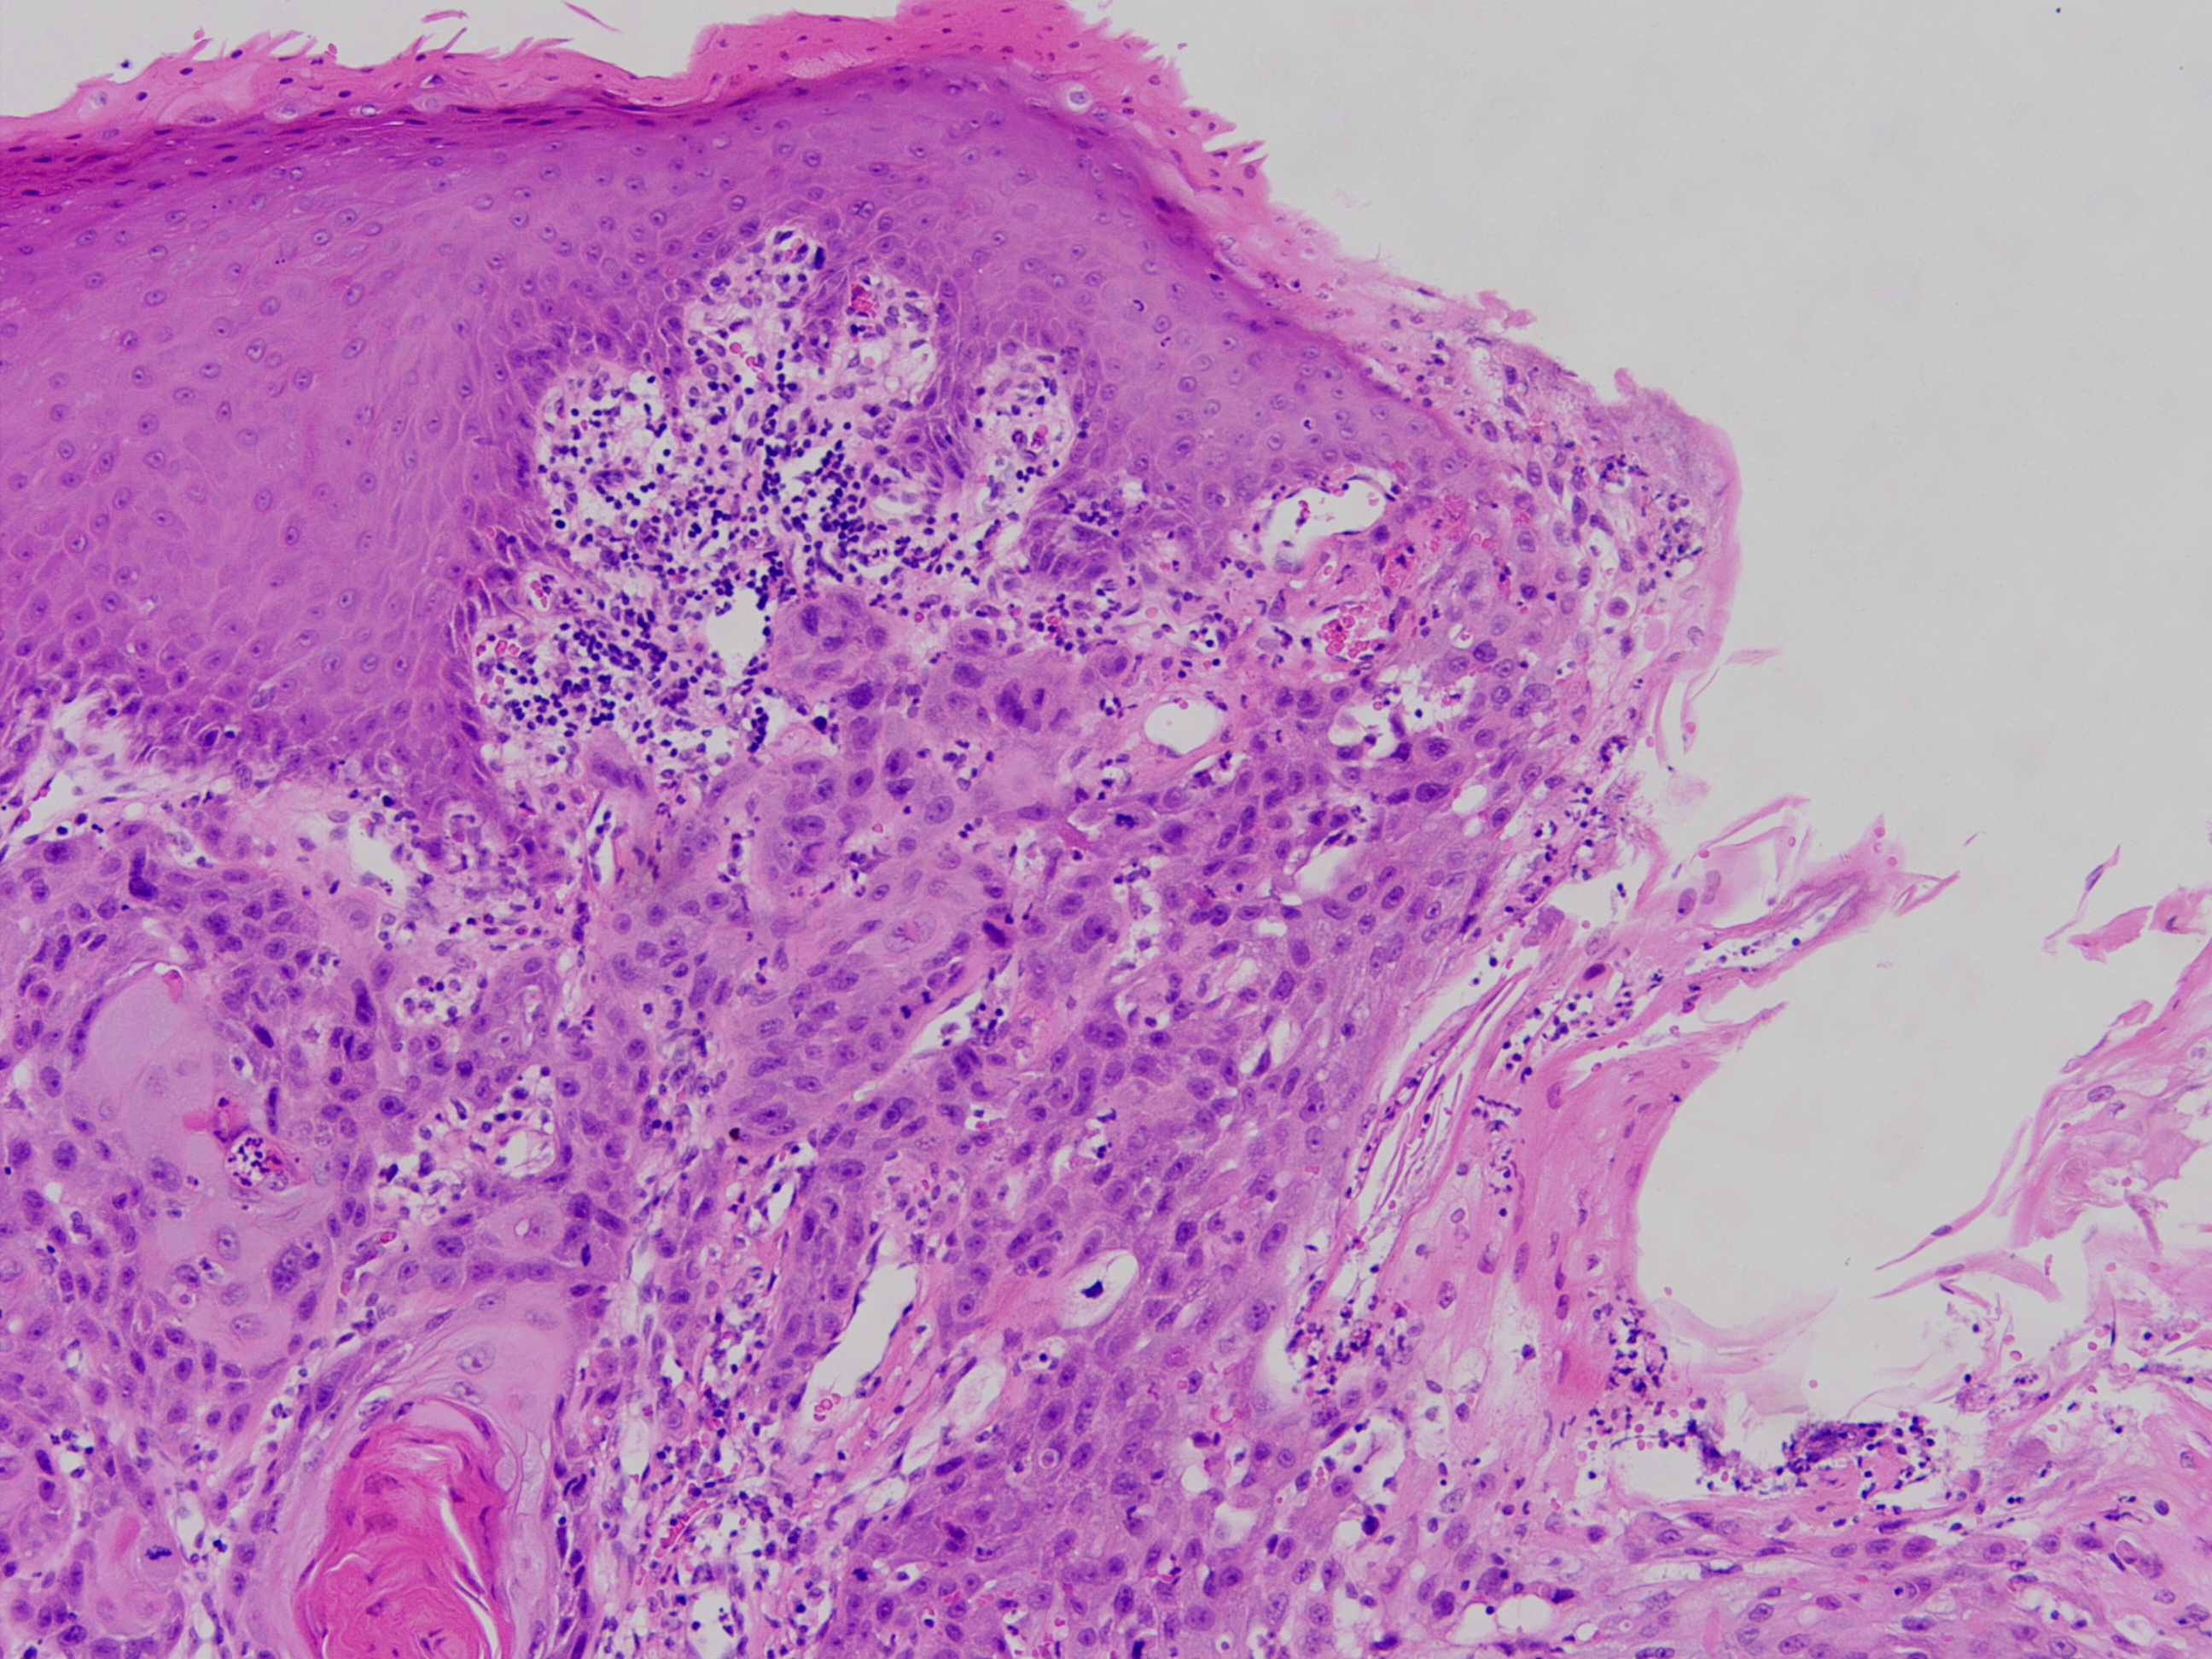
Above: original magnification ×100.
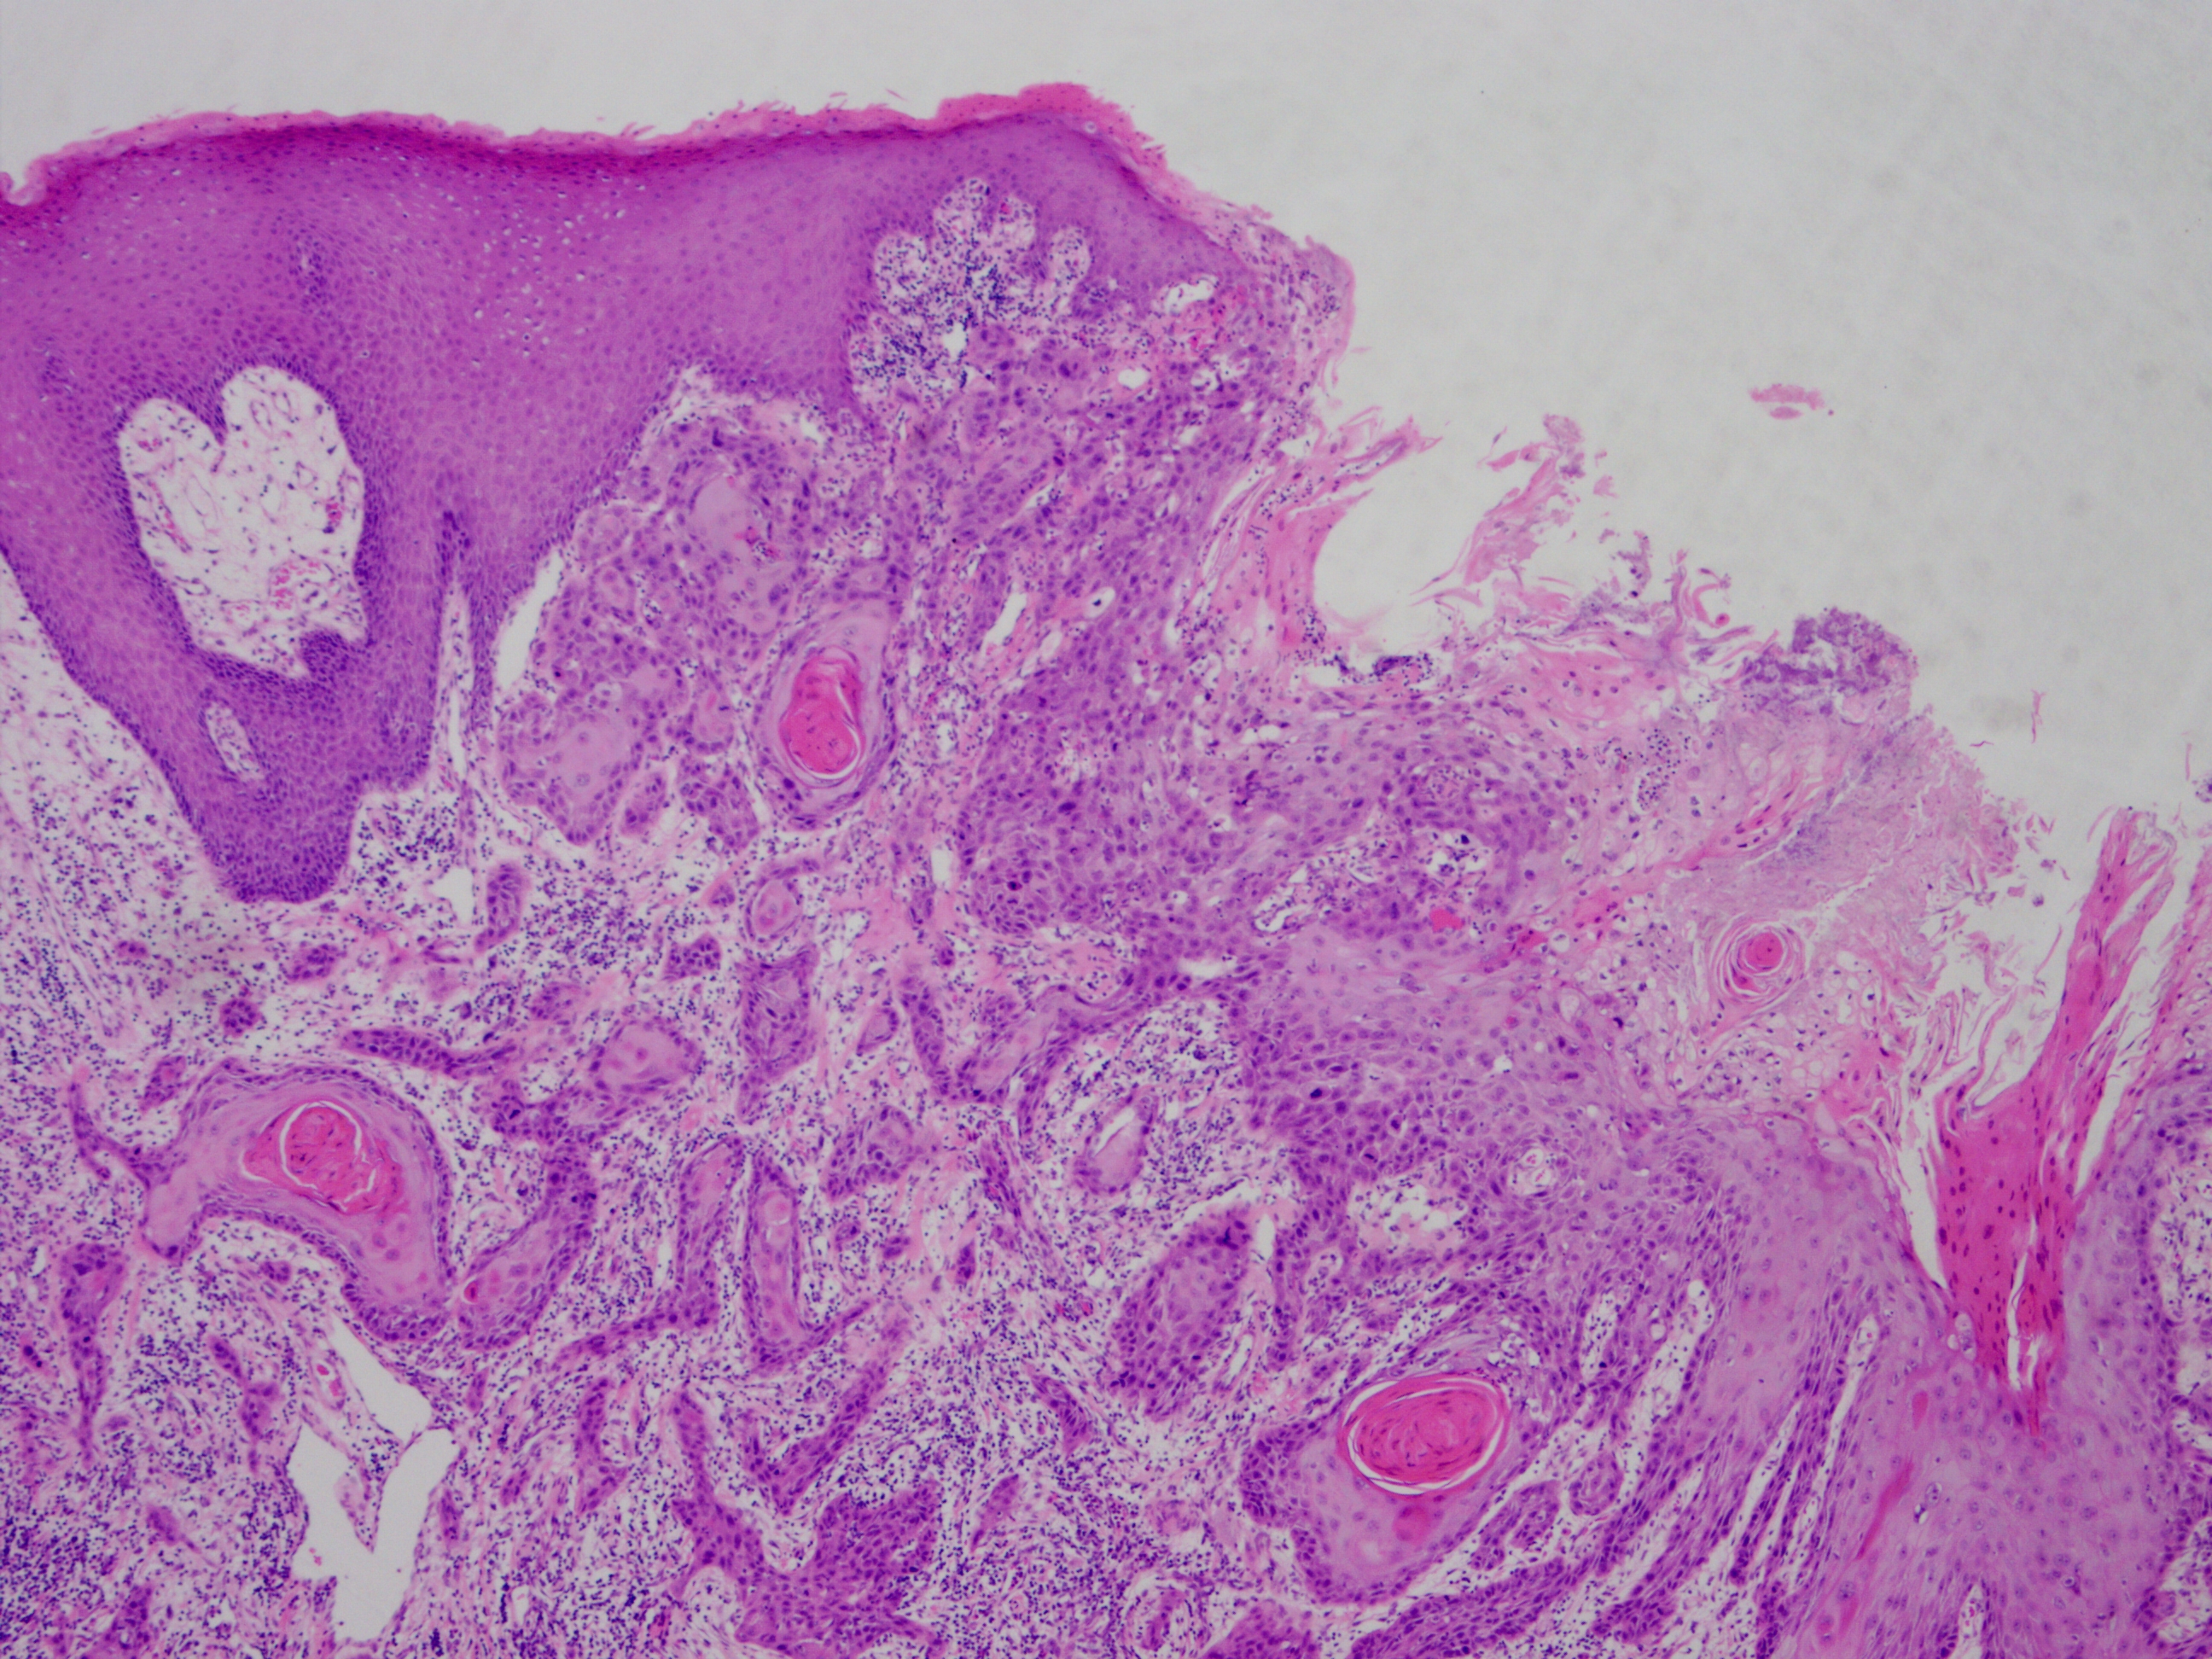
Above: original magnification ×40.
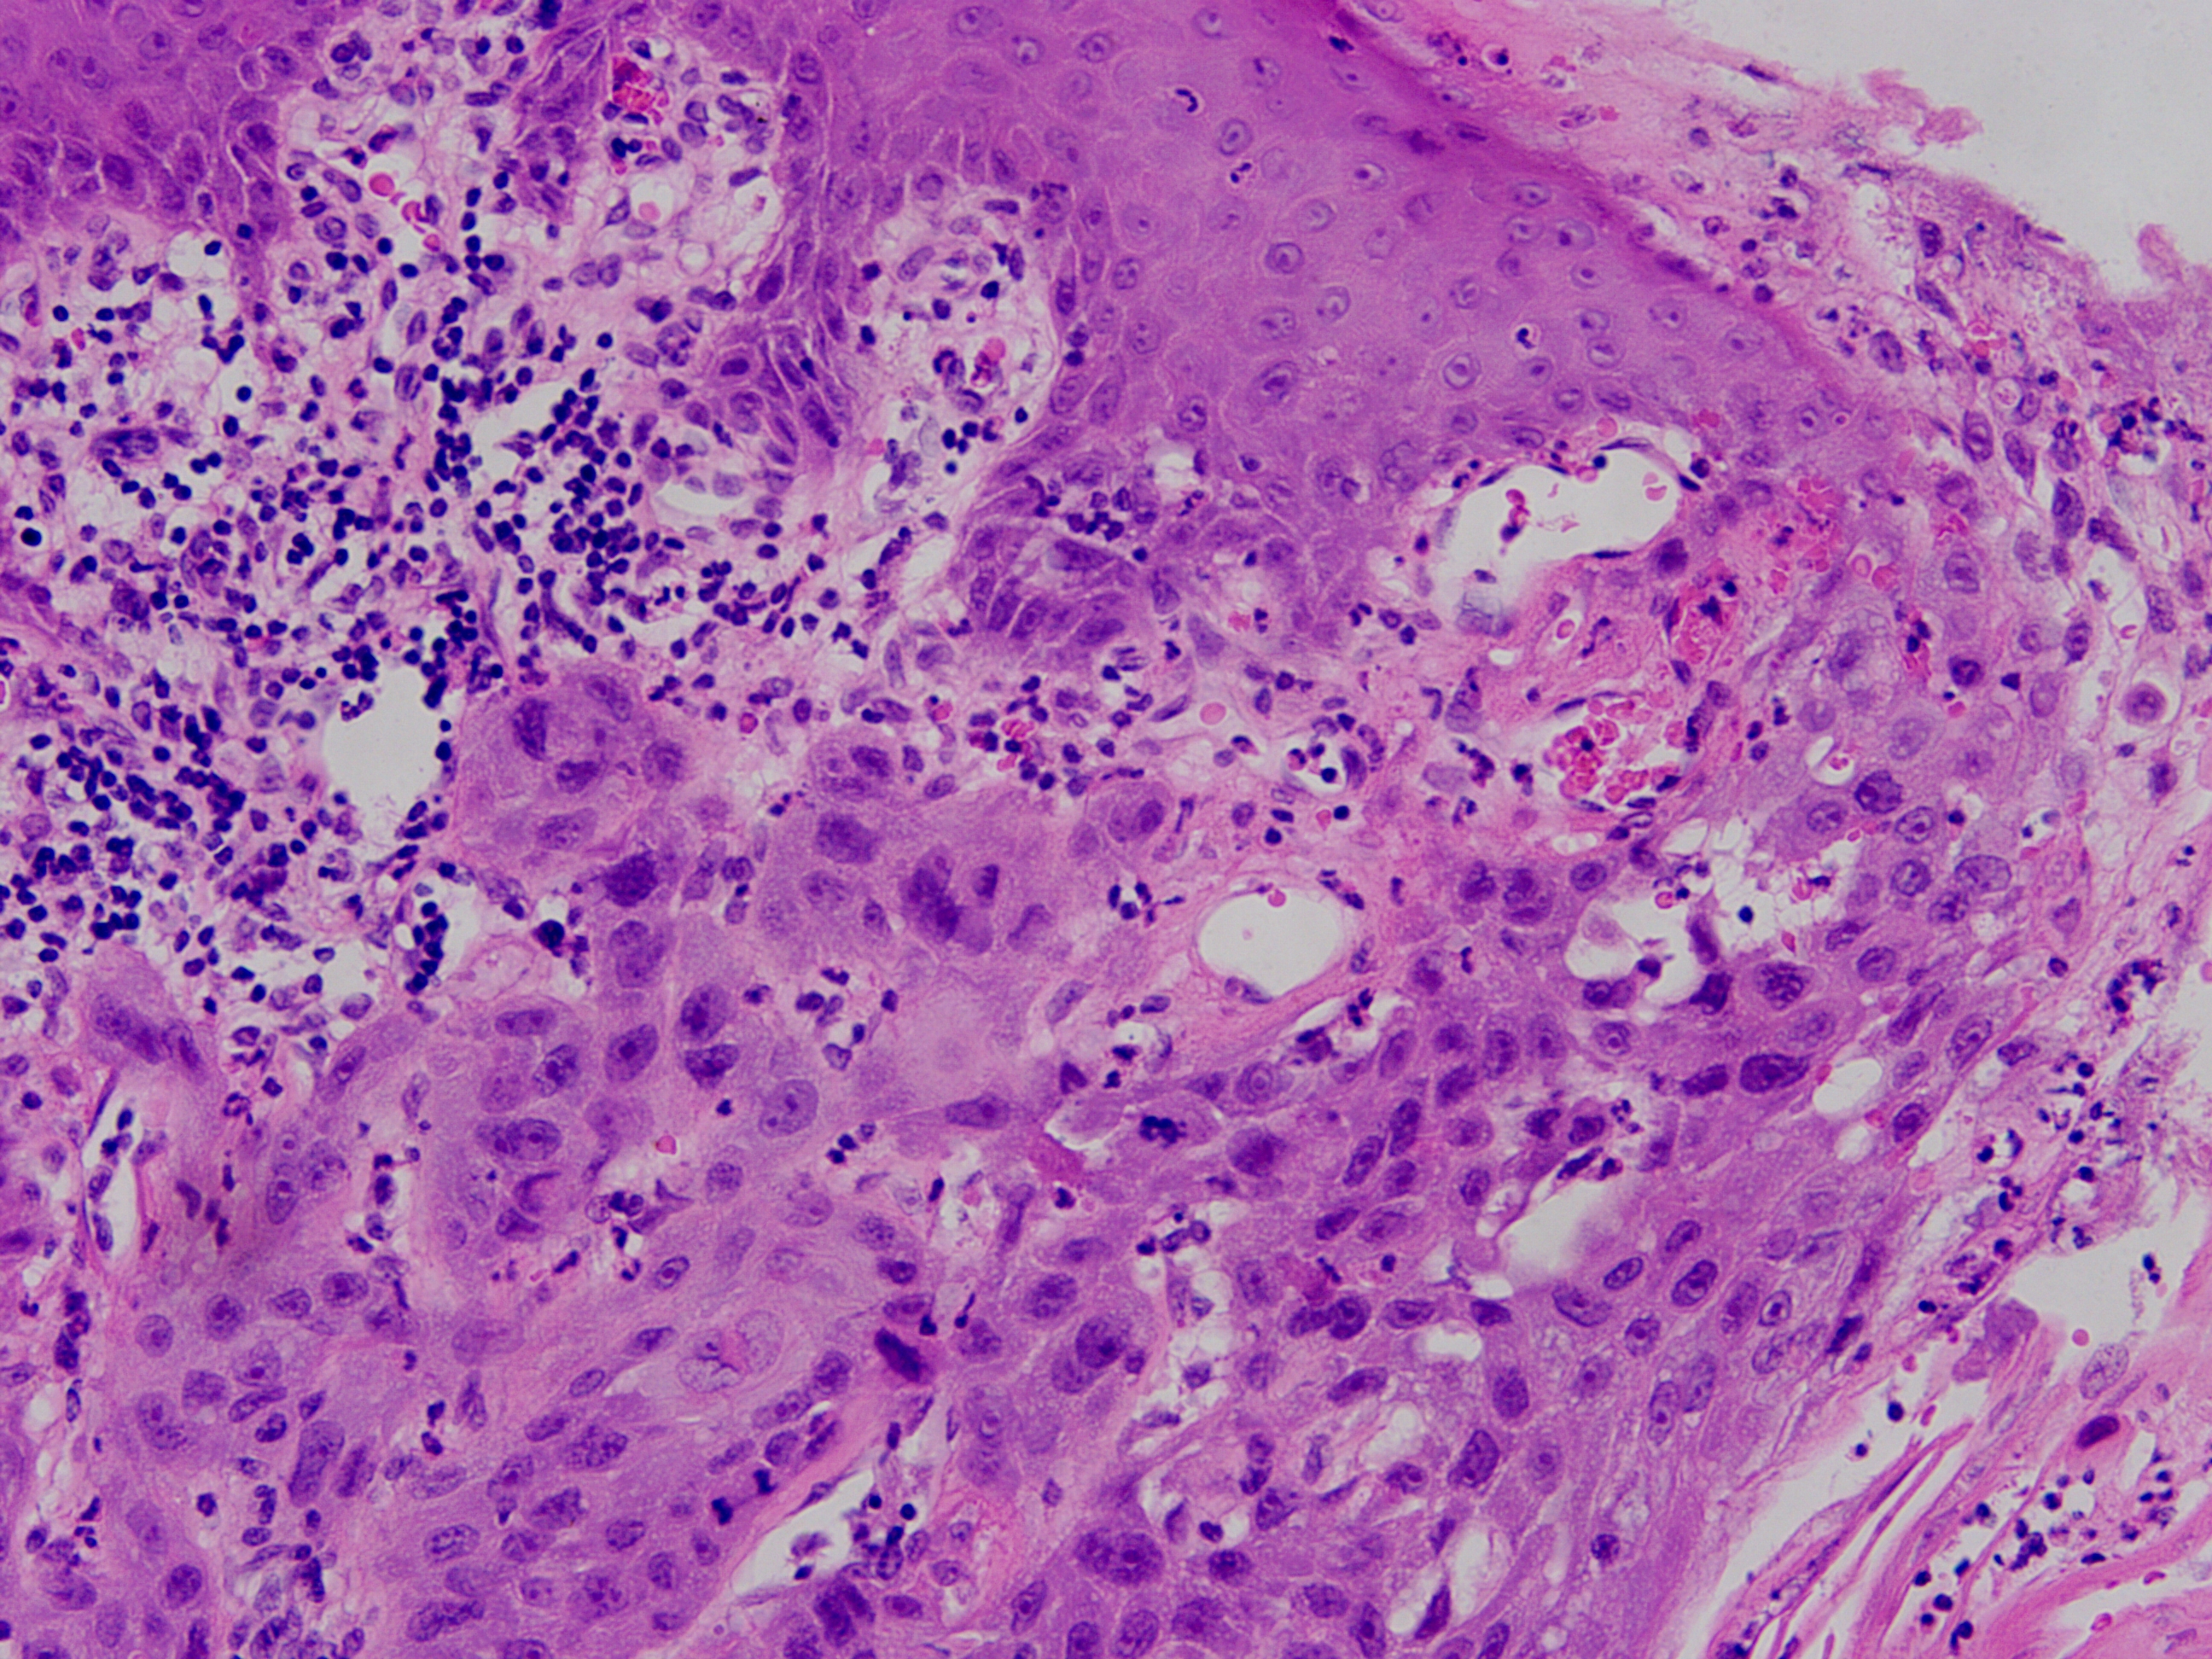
Above: original magnification ×200.
H&E-stained tissue from a patient who had surgery for a lesion of the tongue. The photos show the lesion.
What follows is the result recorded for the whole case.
{
  "diagnosis": "oral squamous cell carcinoma",
  "differentiation": "moderately differentiated"
}